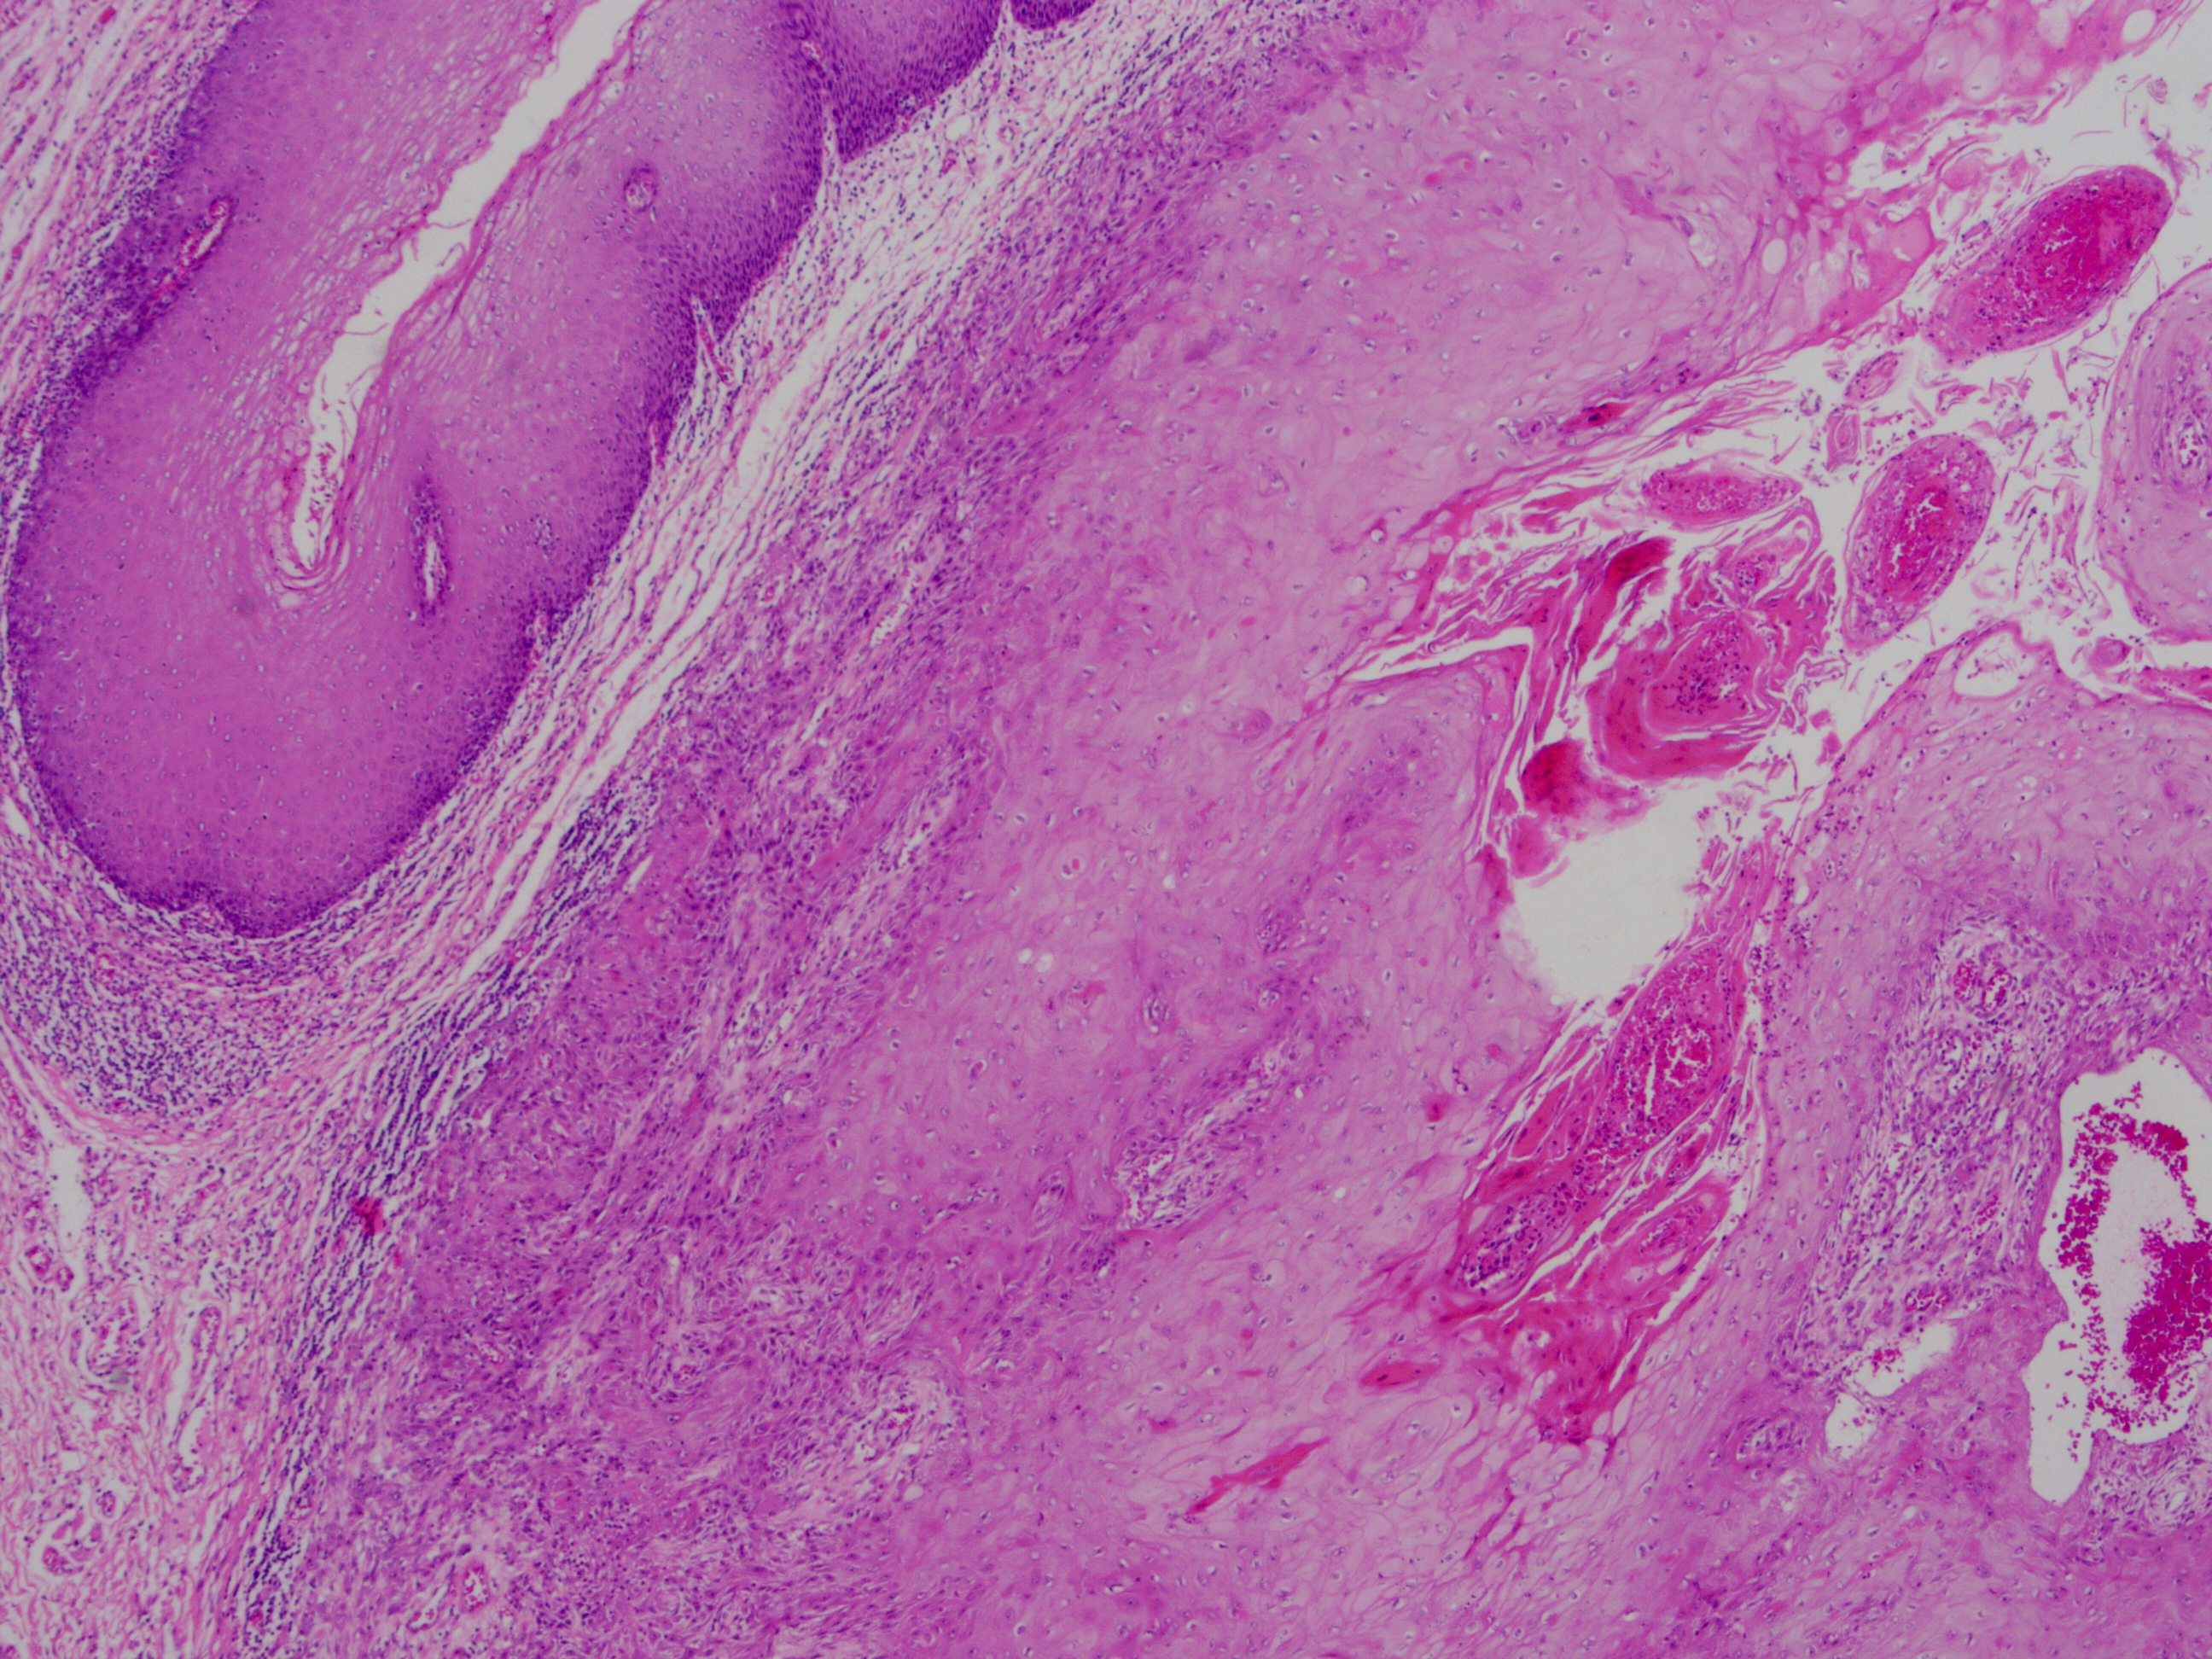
View 1: total magnification 40×.
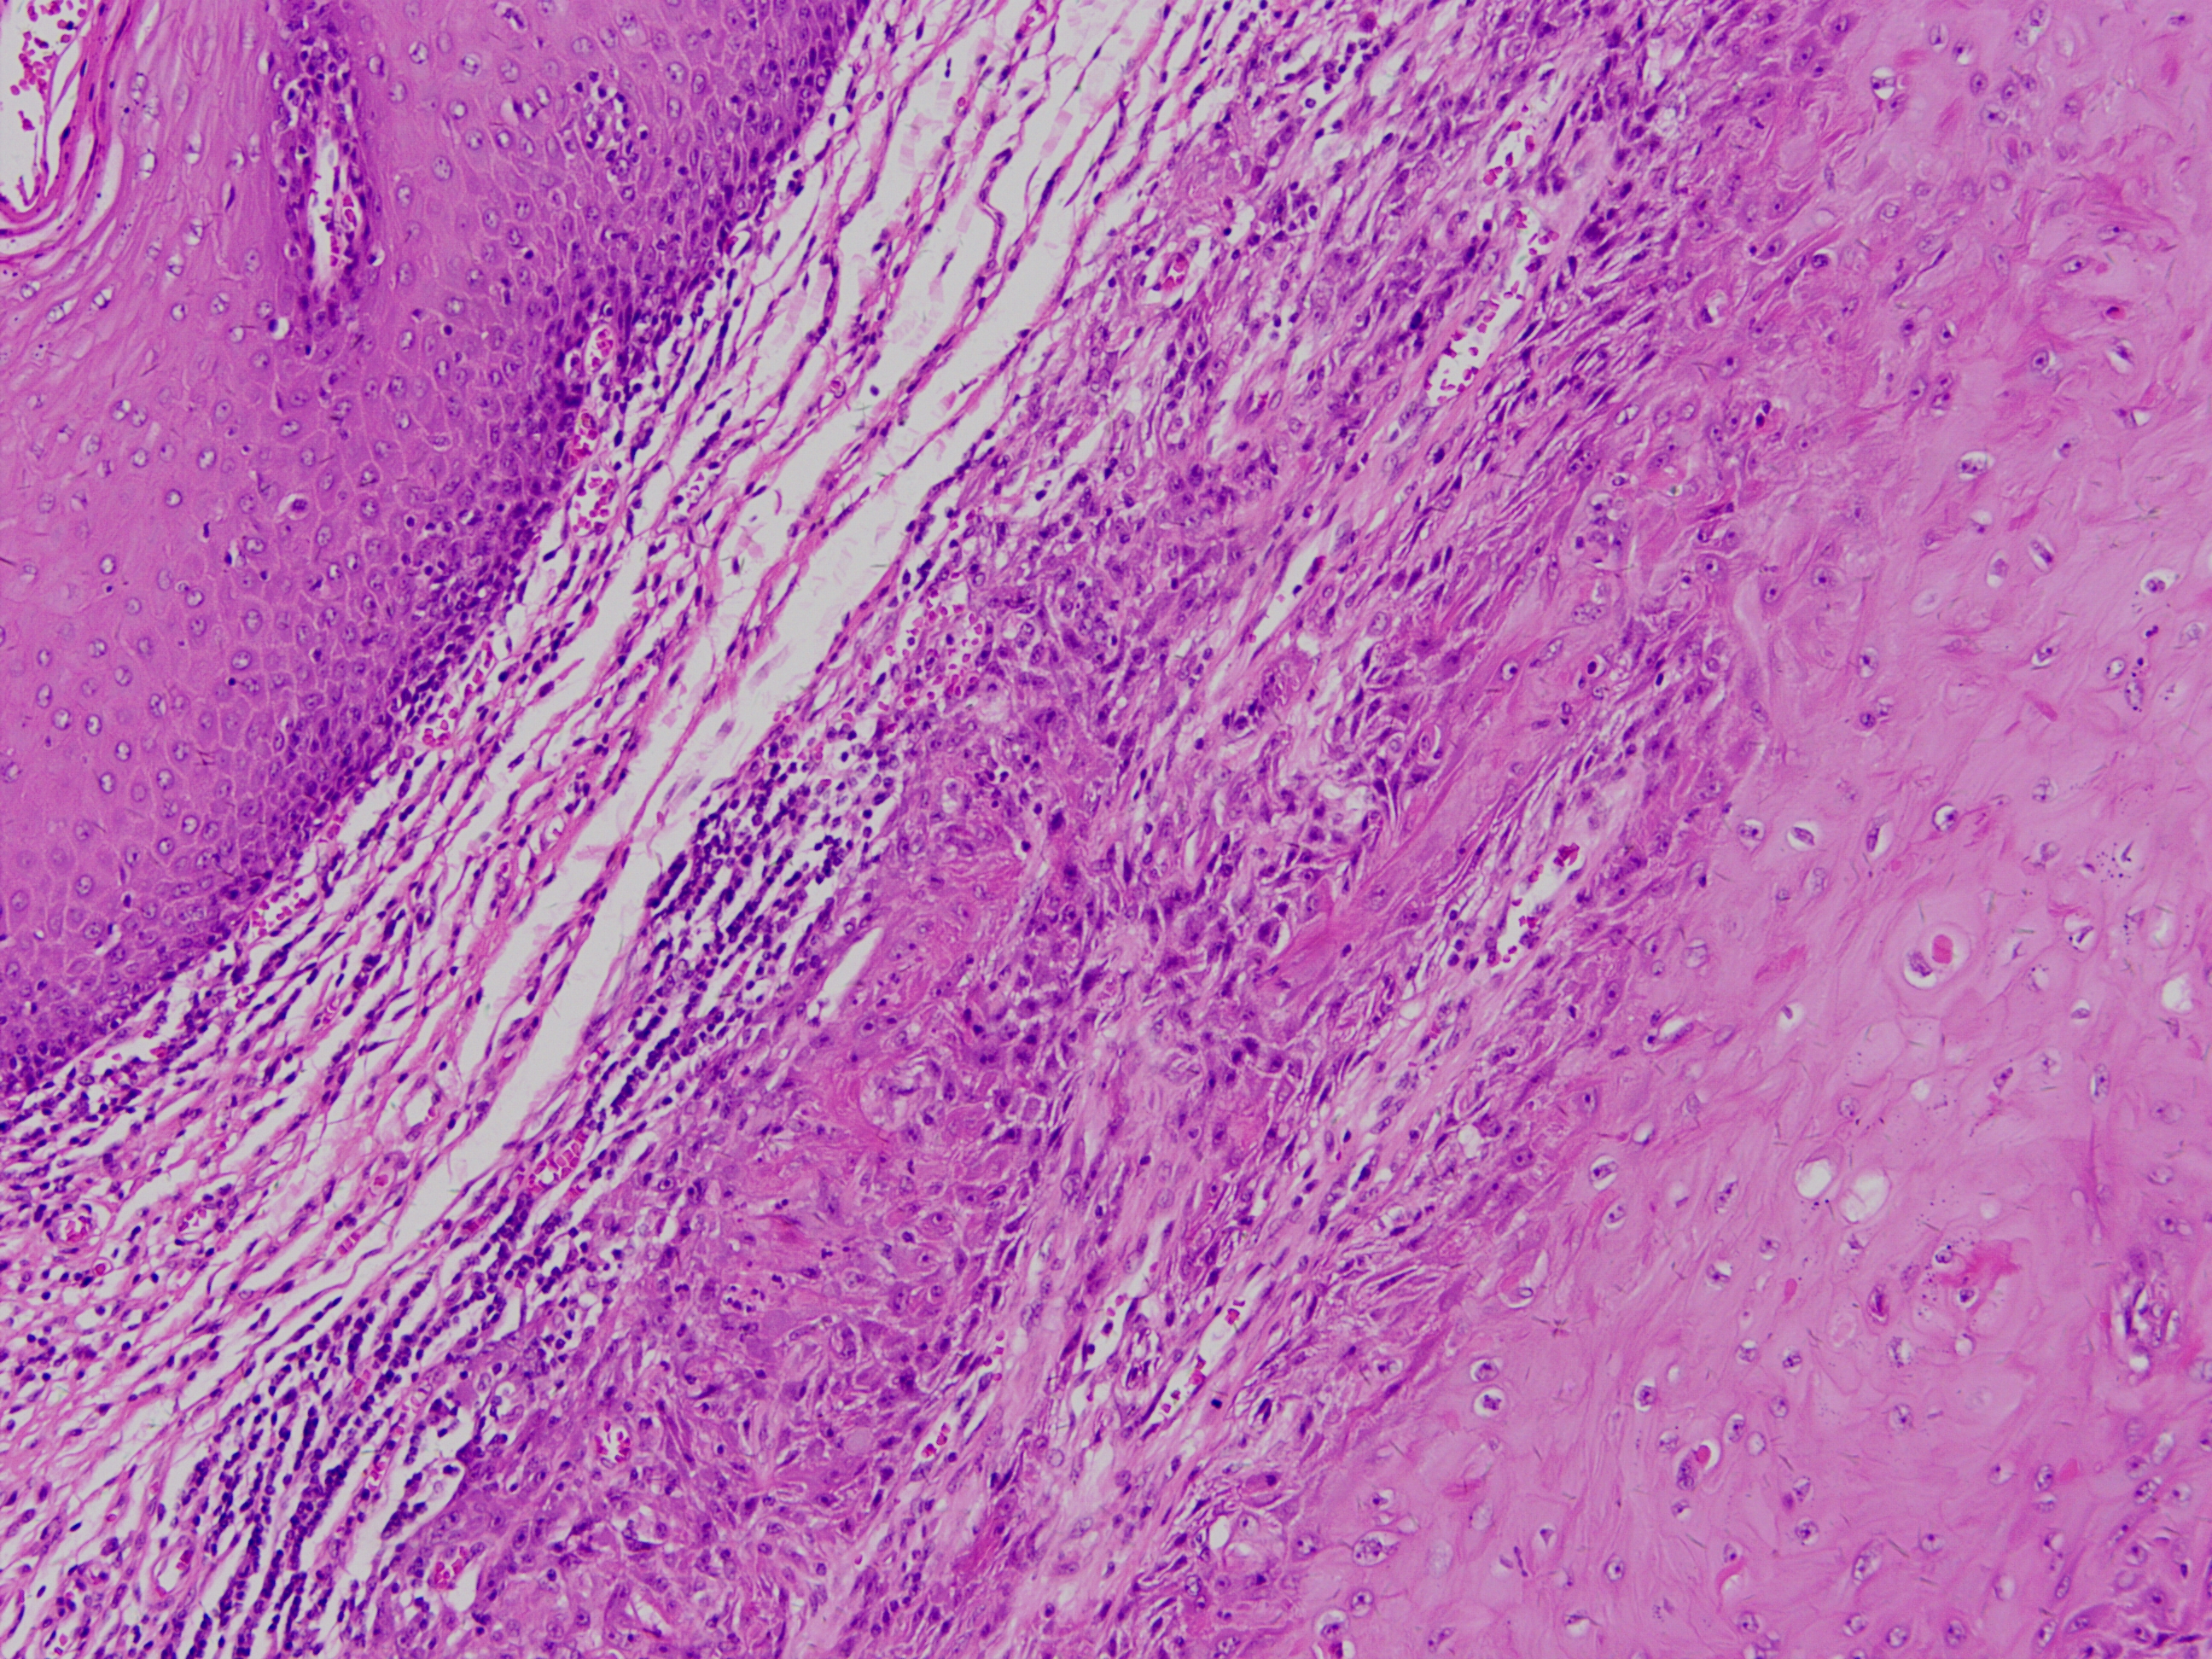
View 2: total magnification 100×.
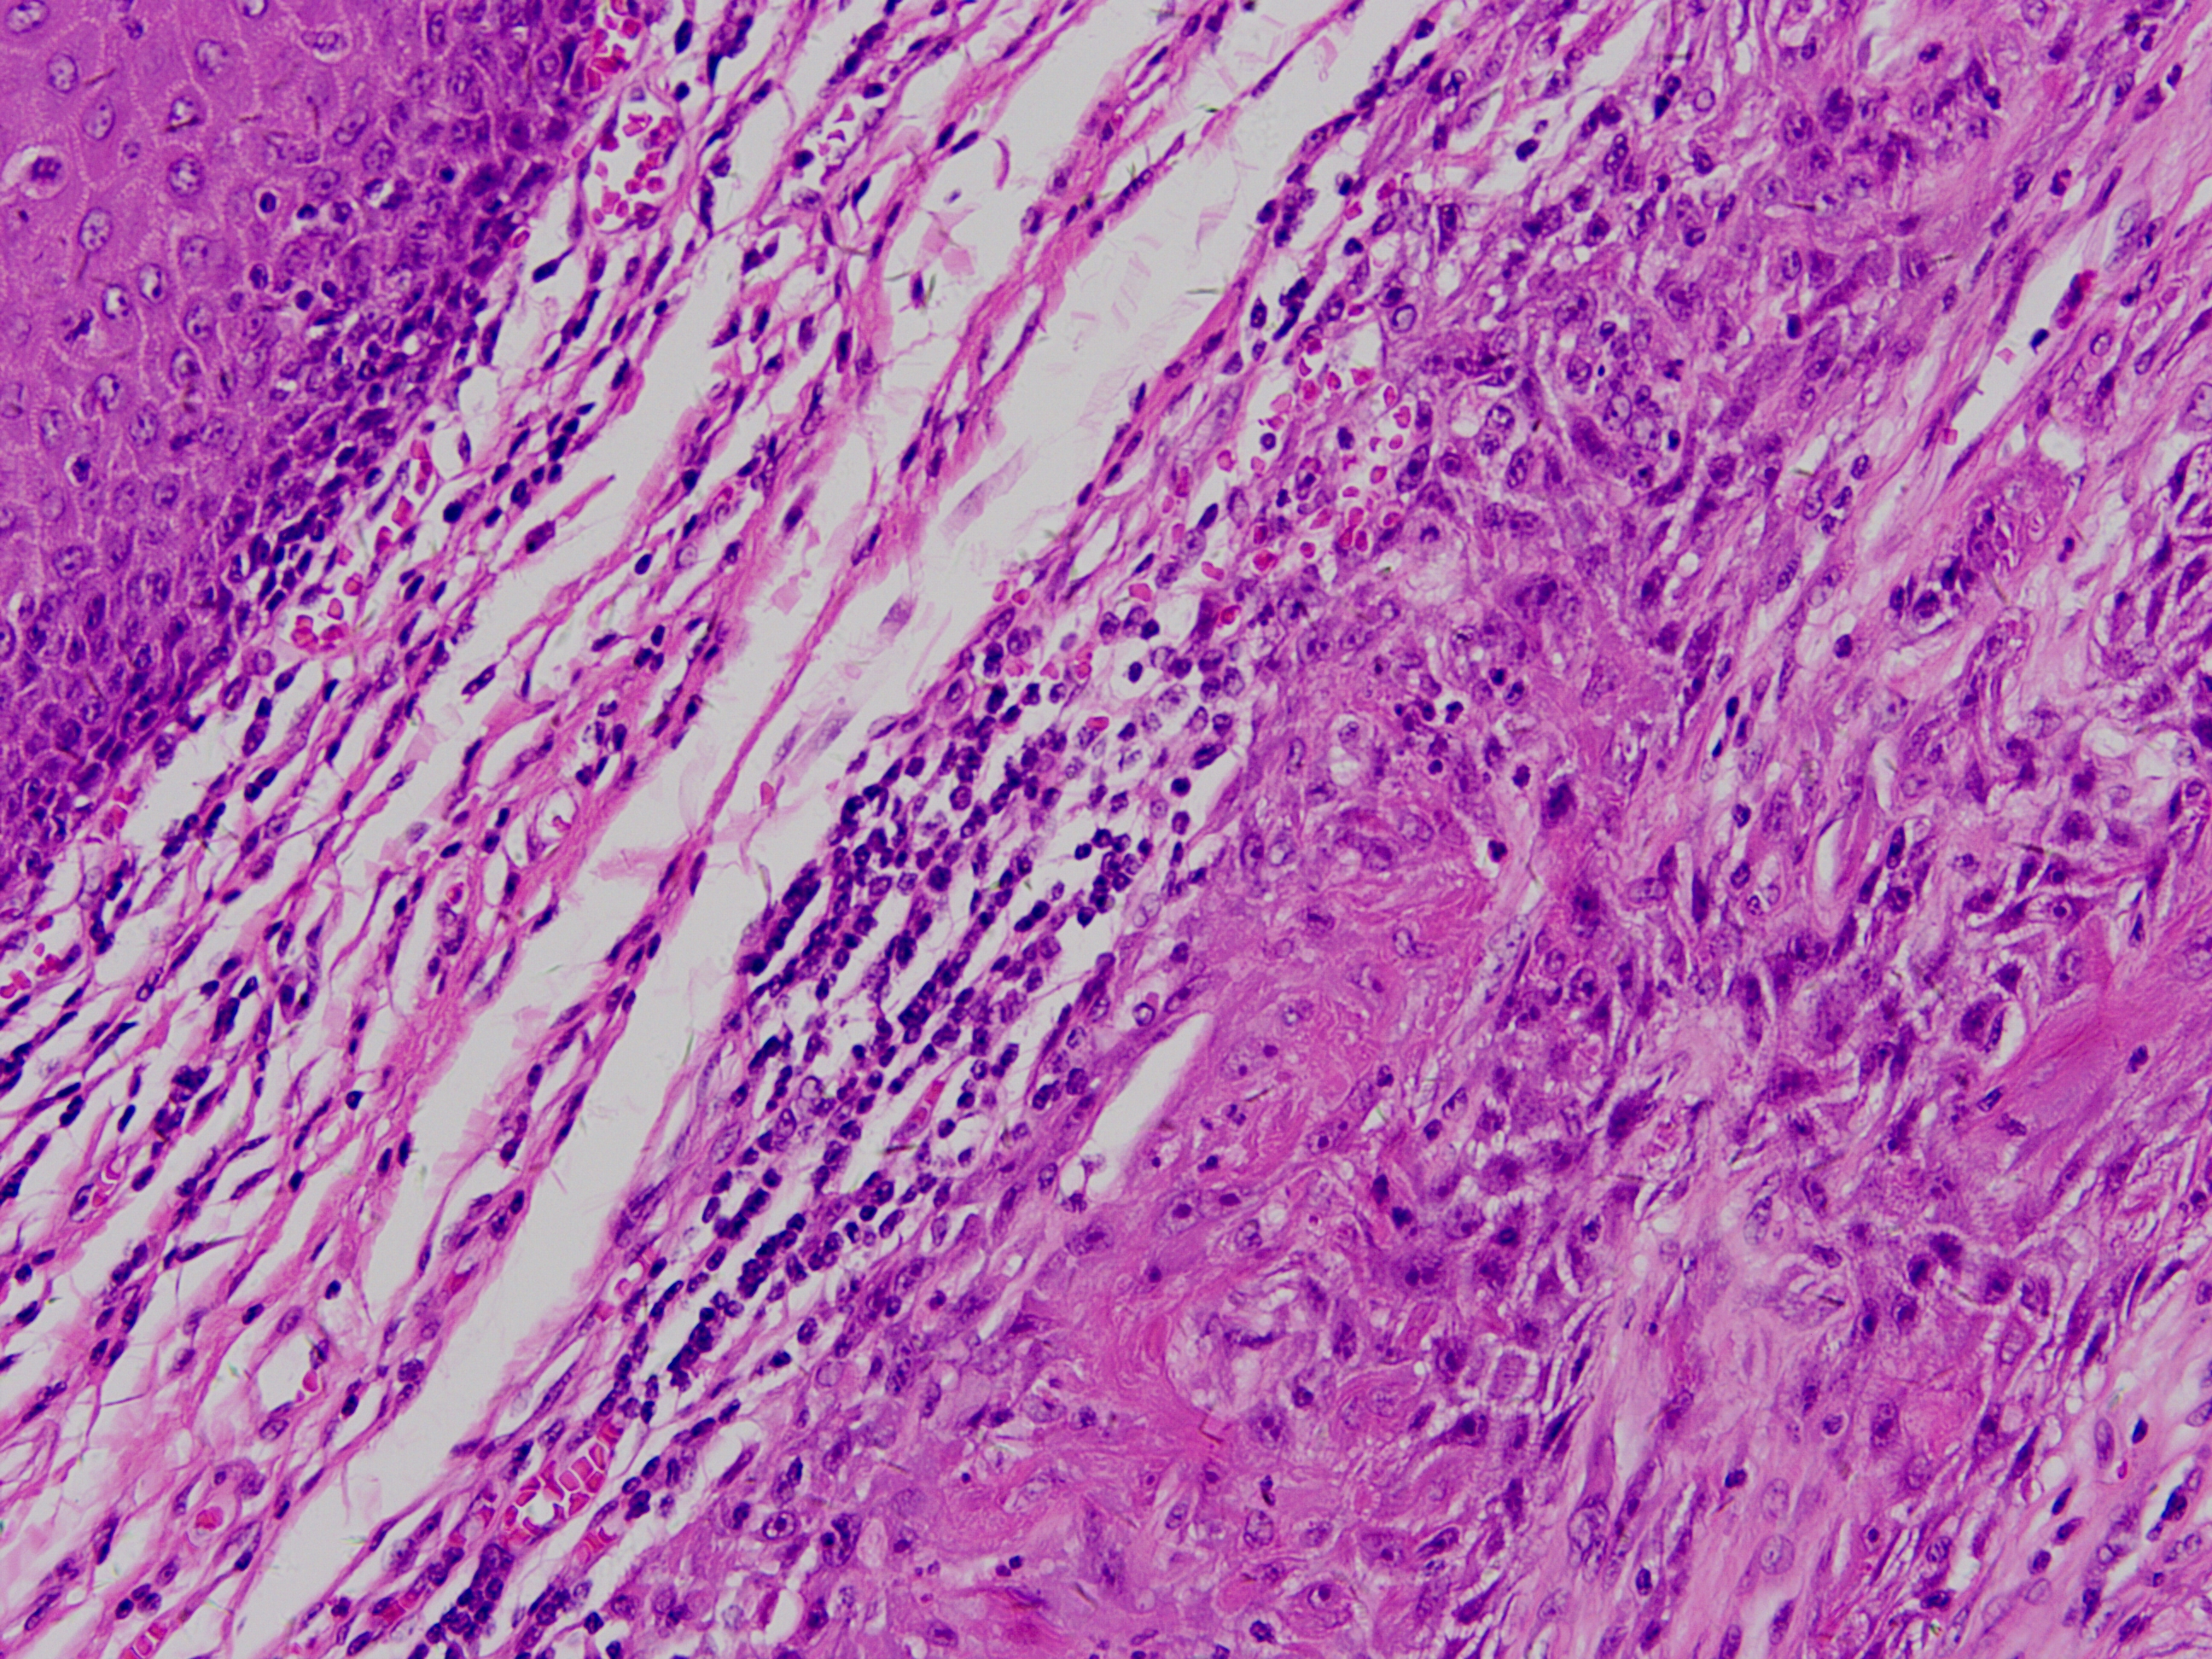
View 3: total magnification 200×.
H&E section from the gingiva or jaw showing the tumor.
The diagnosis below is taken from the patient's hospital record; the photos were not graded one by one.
{
  "diagnosis": "squamous cell carcinoma",
  "differentiation": "moderately differentiated"
}